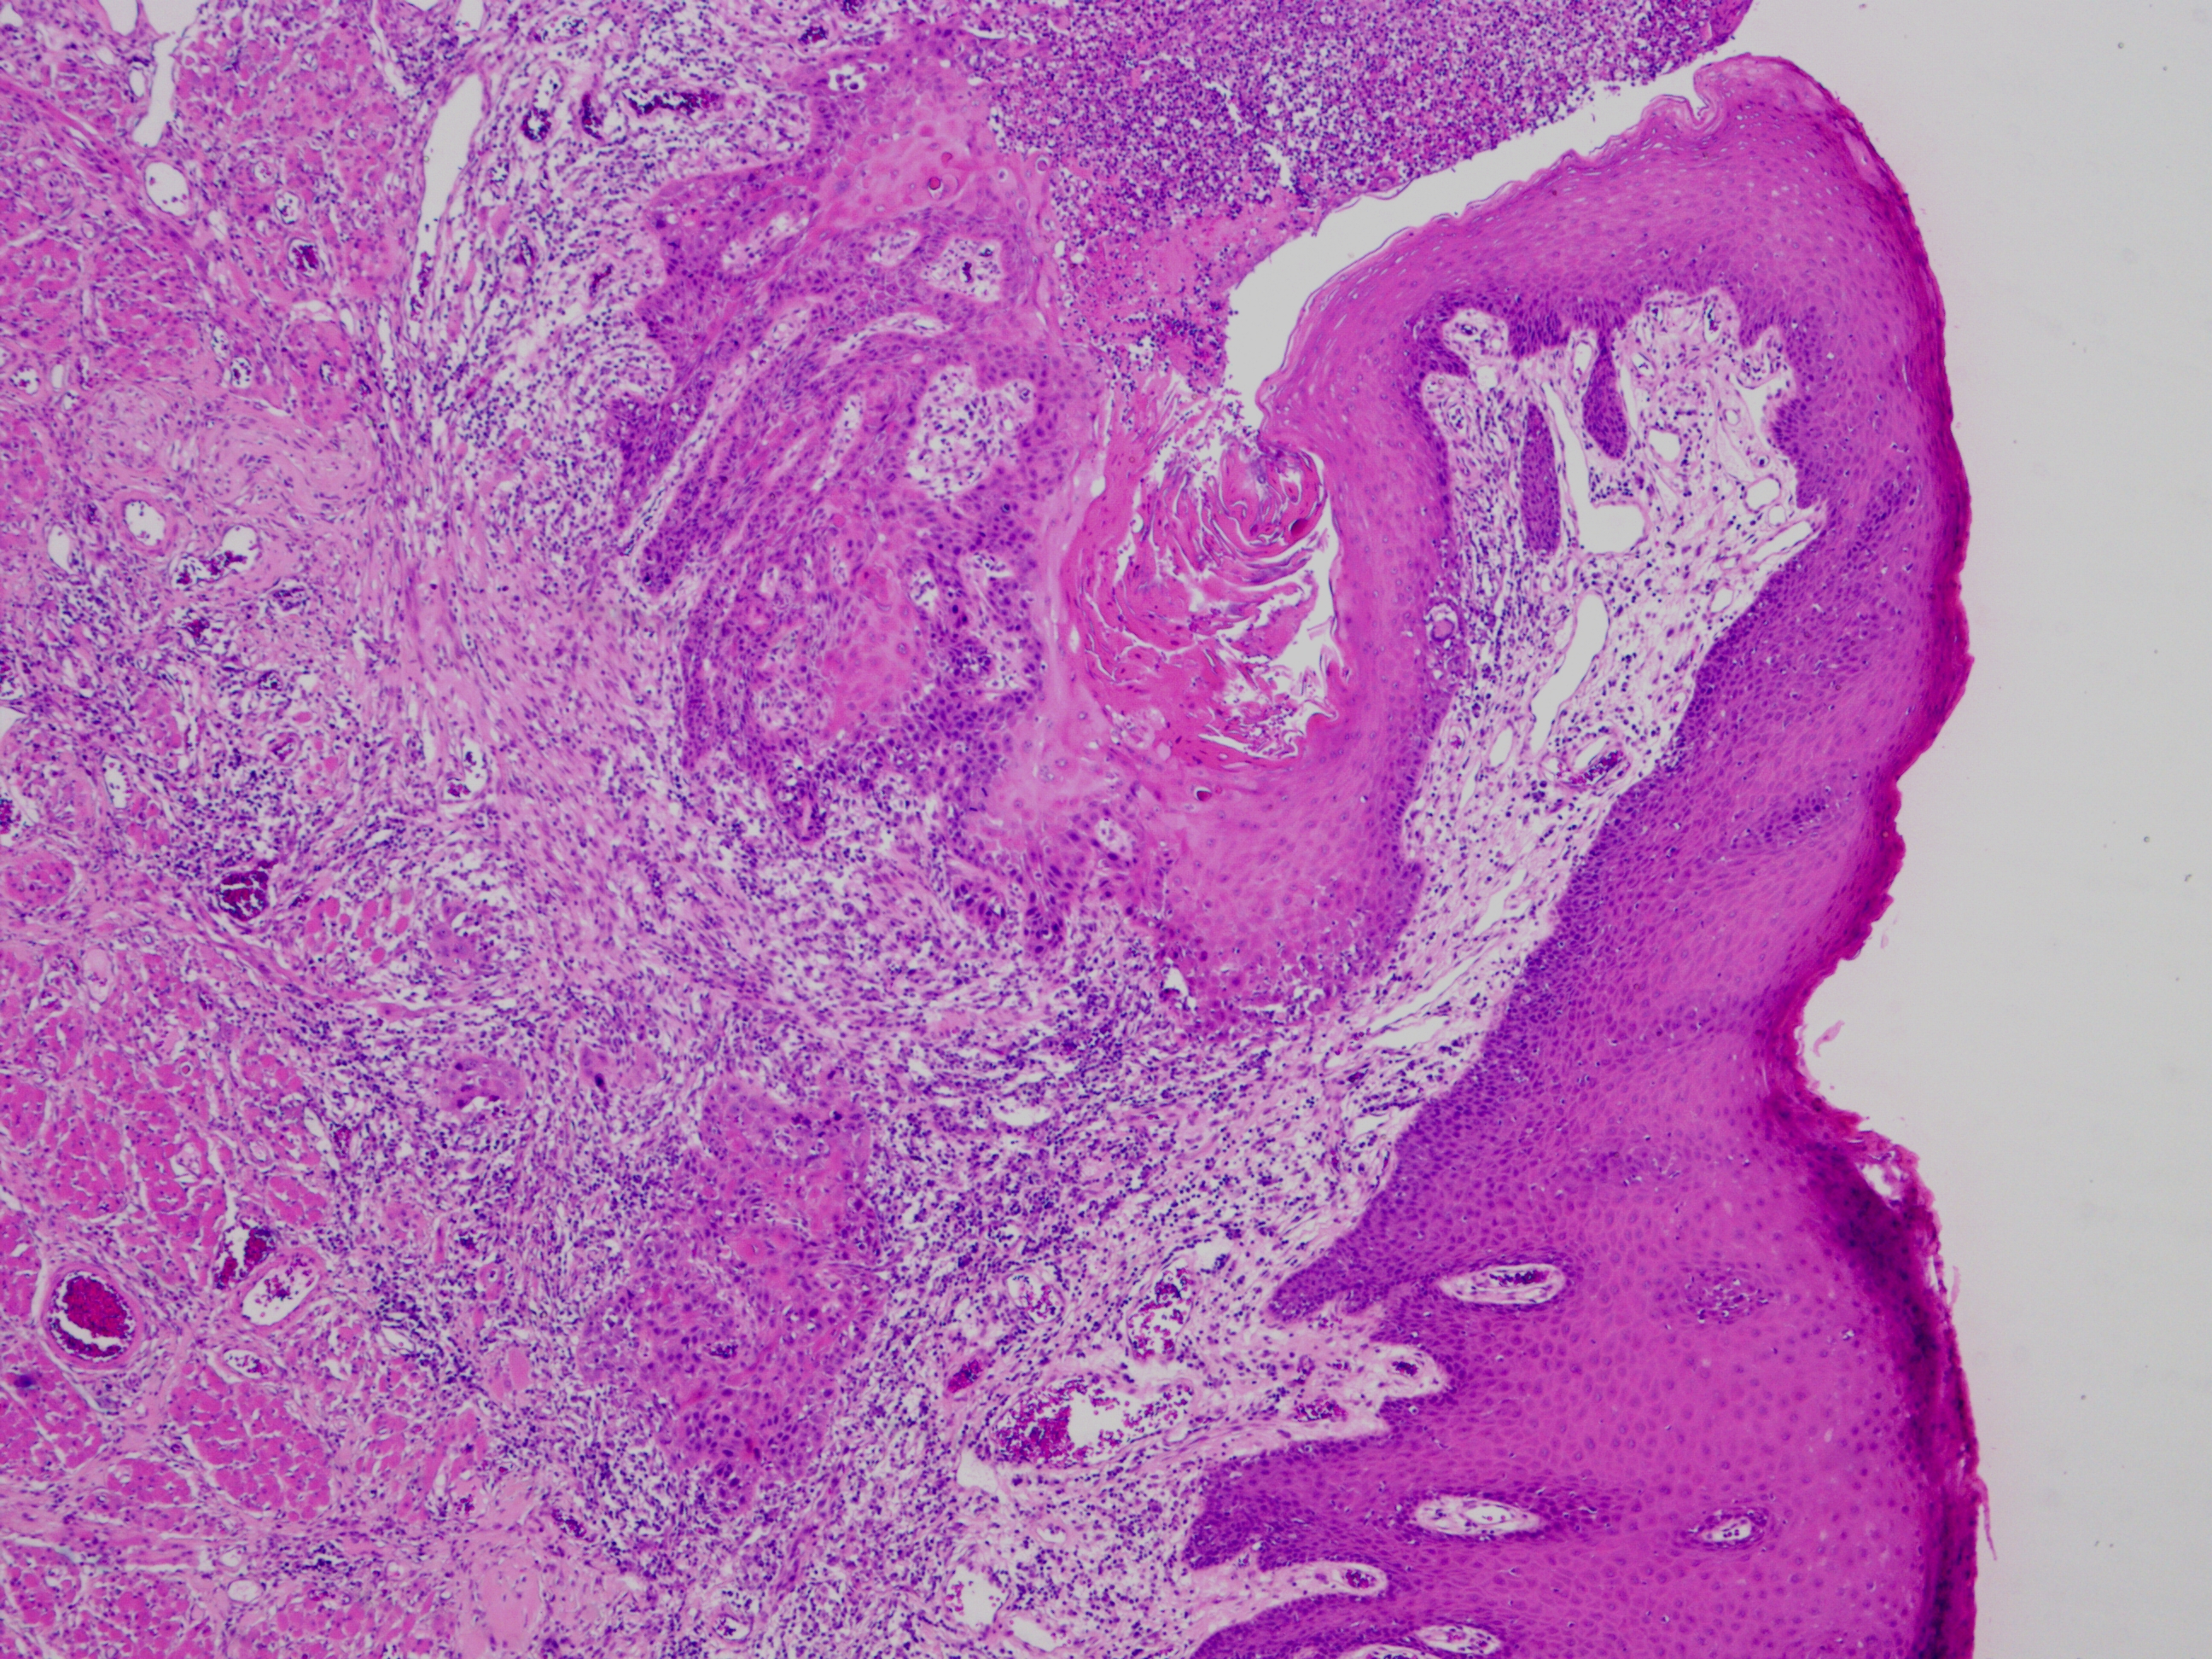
Figure 1. H&E, original magnification ×40.
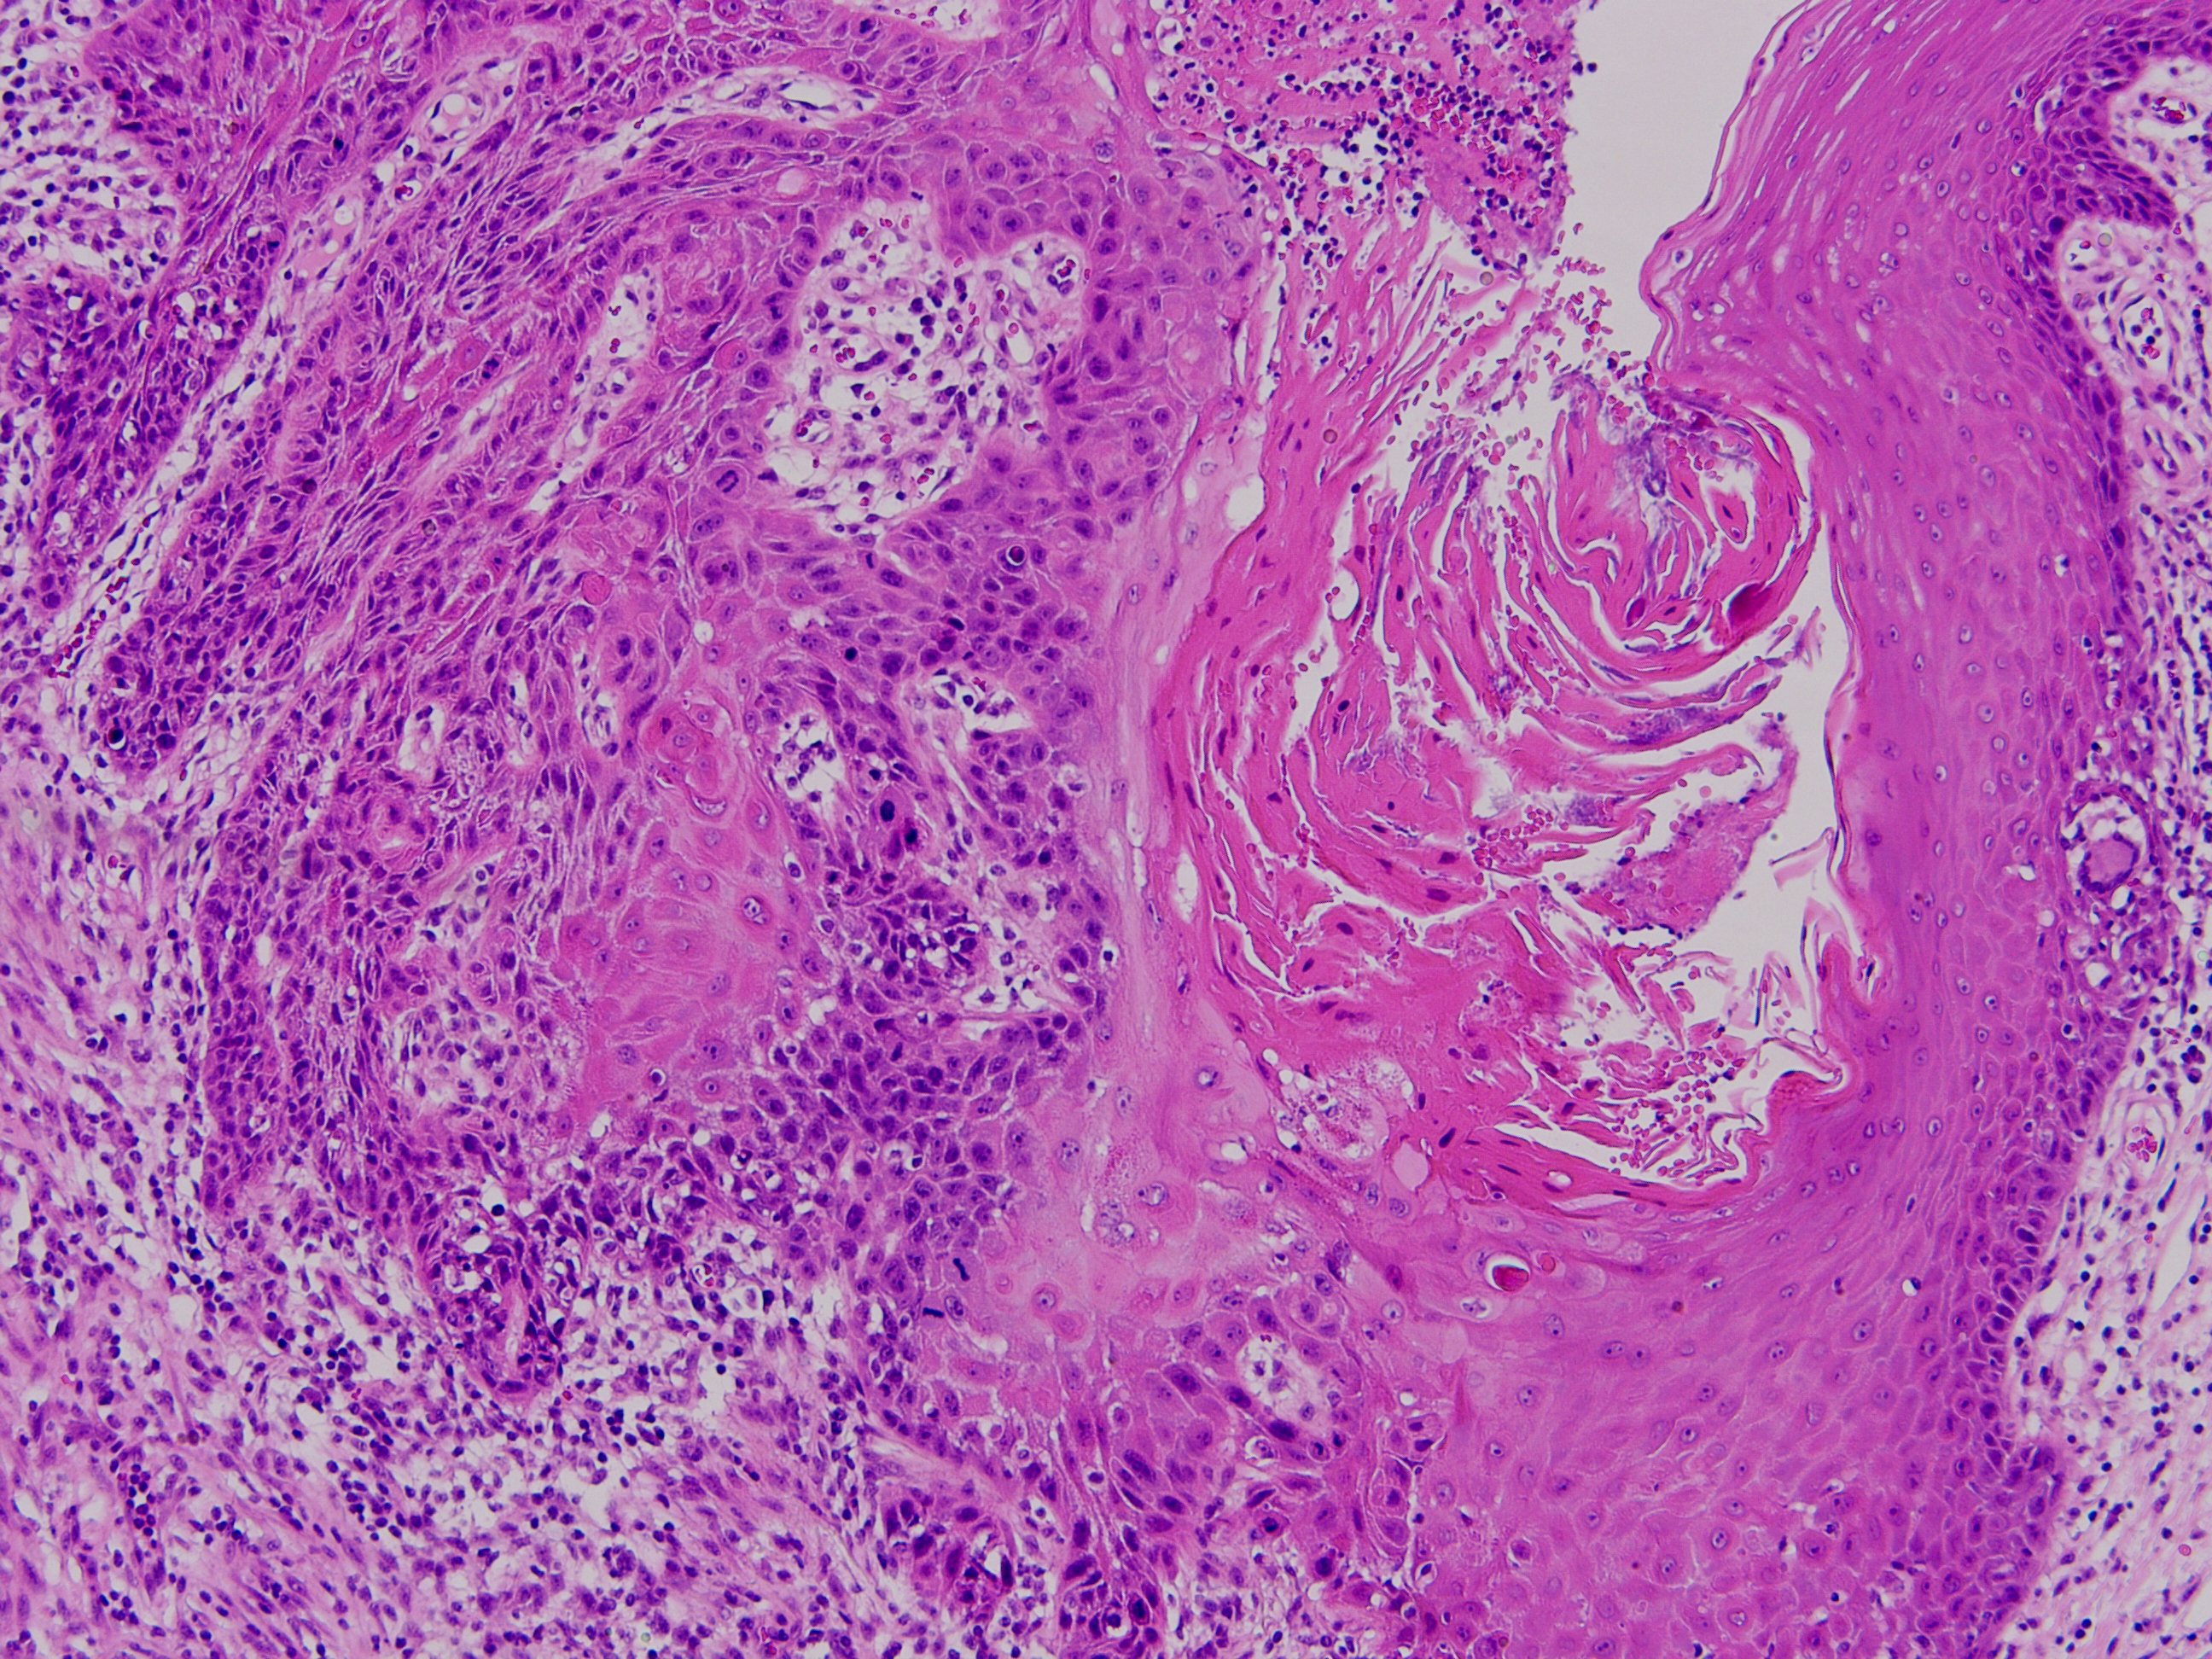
Figure 2. H&E, original magnification ×100.
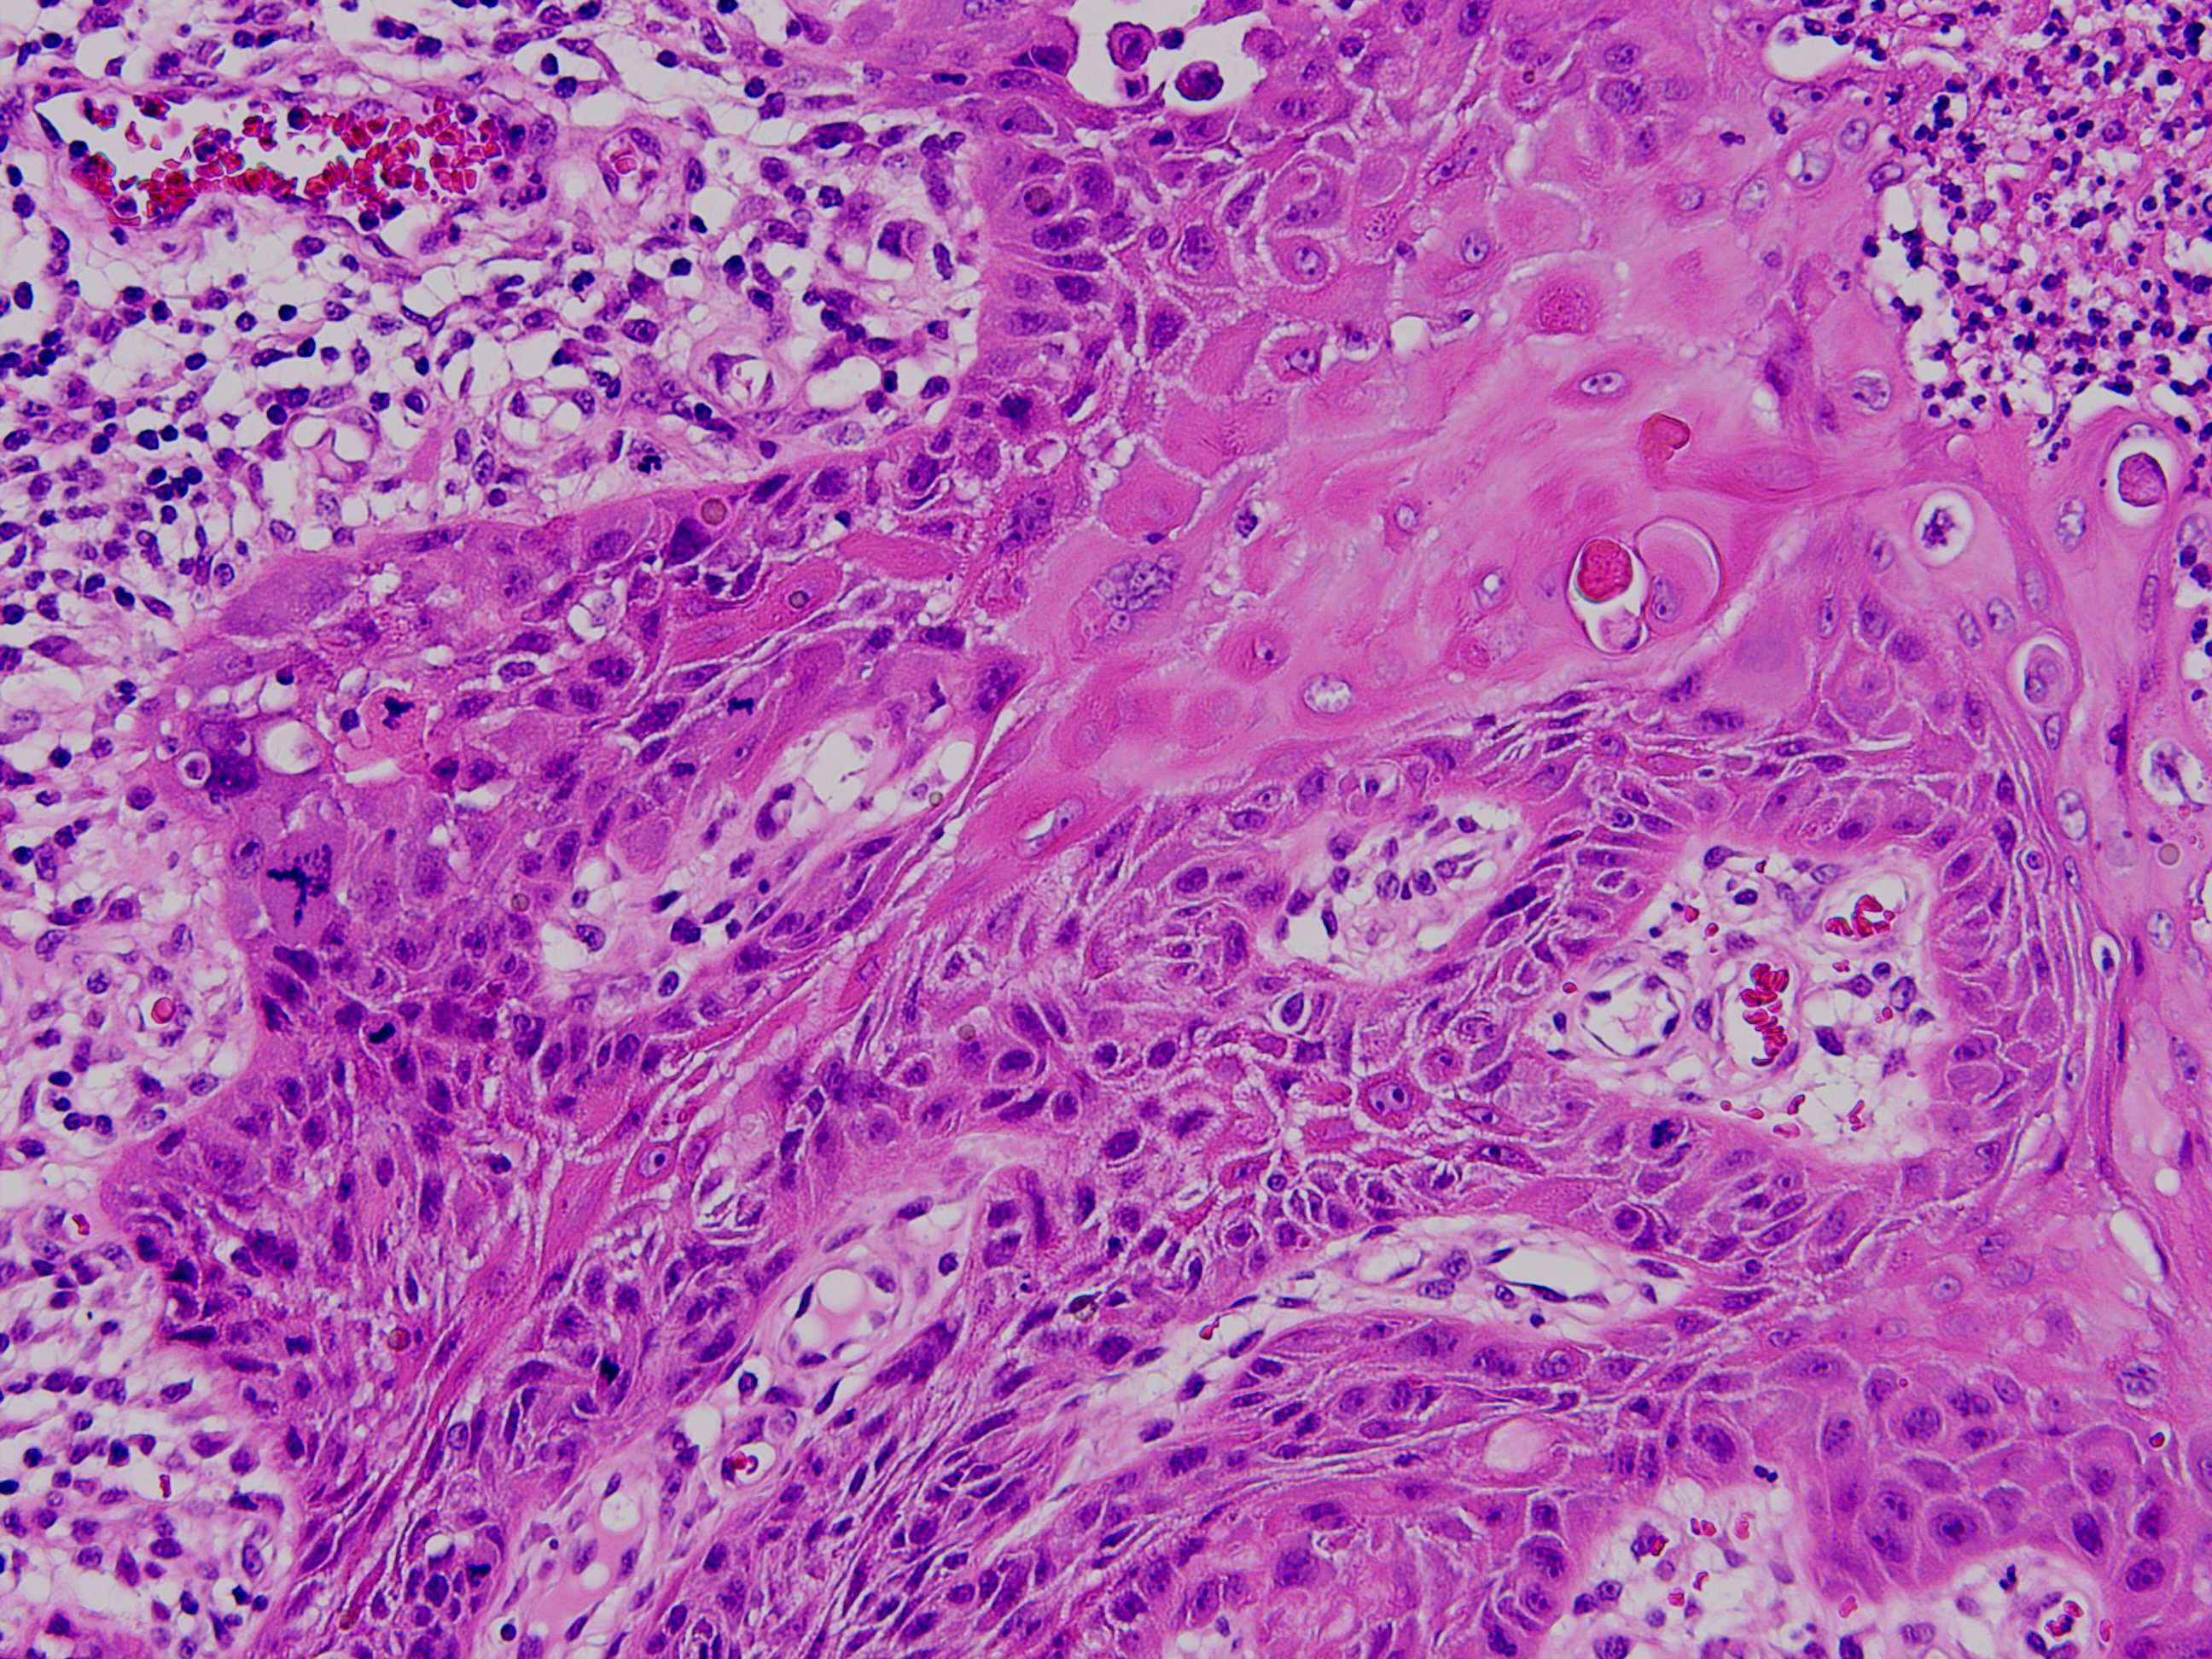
Figure 3. H&E, original magnification ×200.
H&E section from the tongue showing the lesion.
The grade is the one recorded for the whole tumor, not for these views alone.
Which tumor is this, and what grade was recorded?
Moderately differentiated oral squamous cell carcinoma.